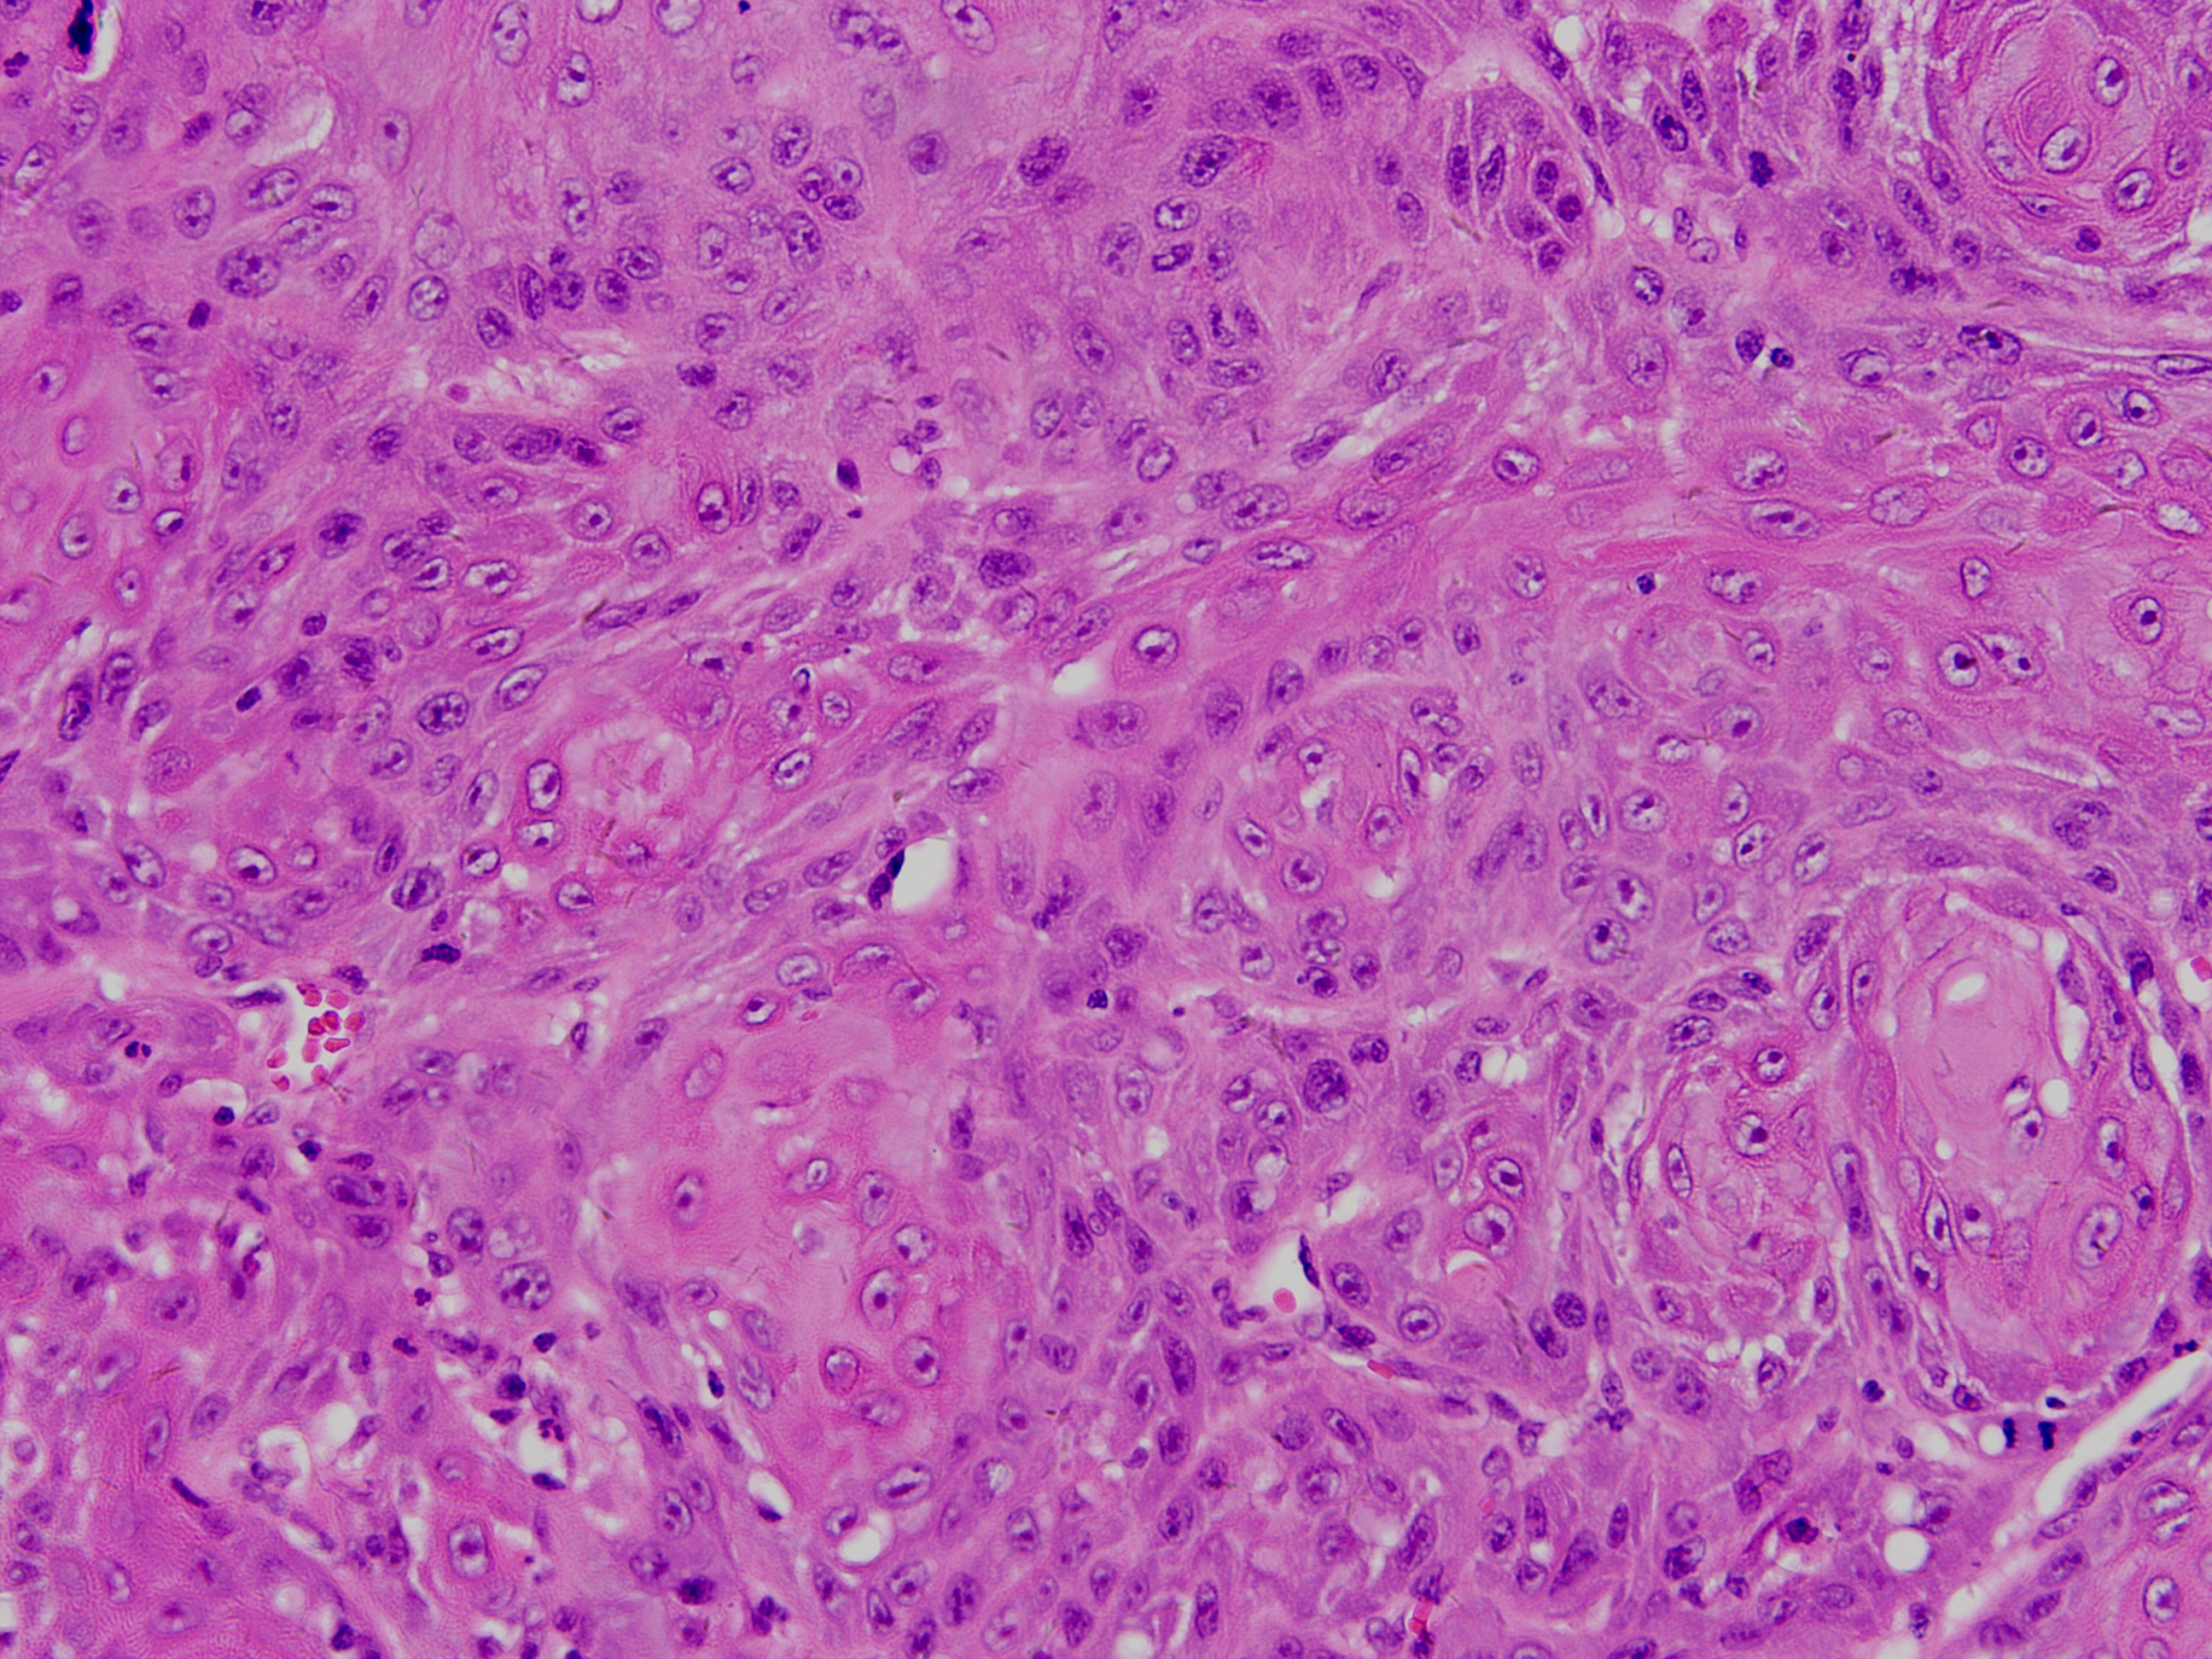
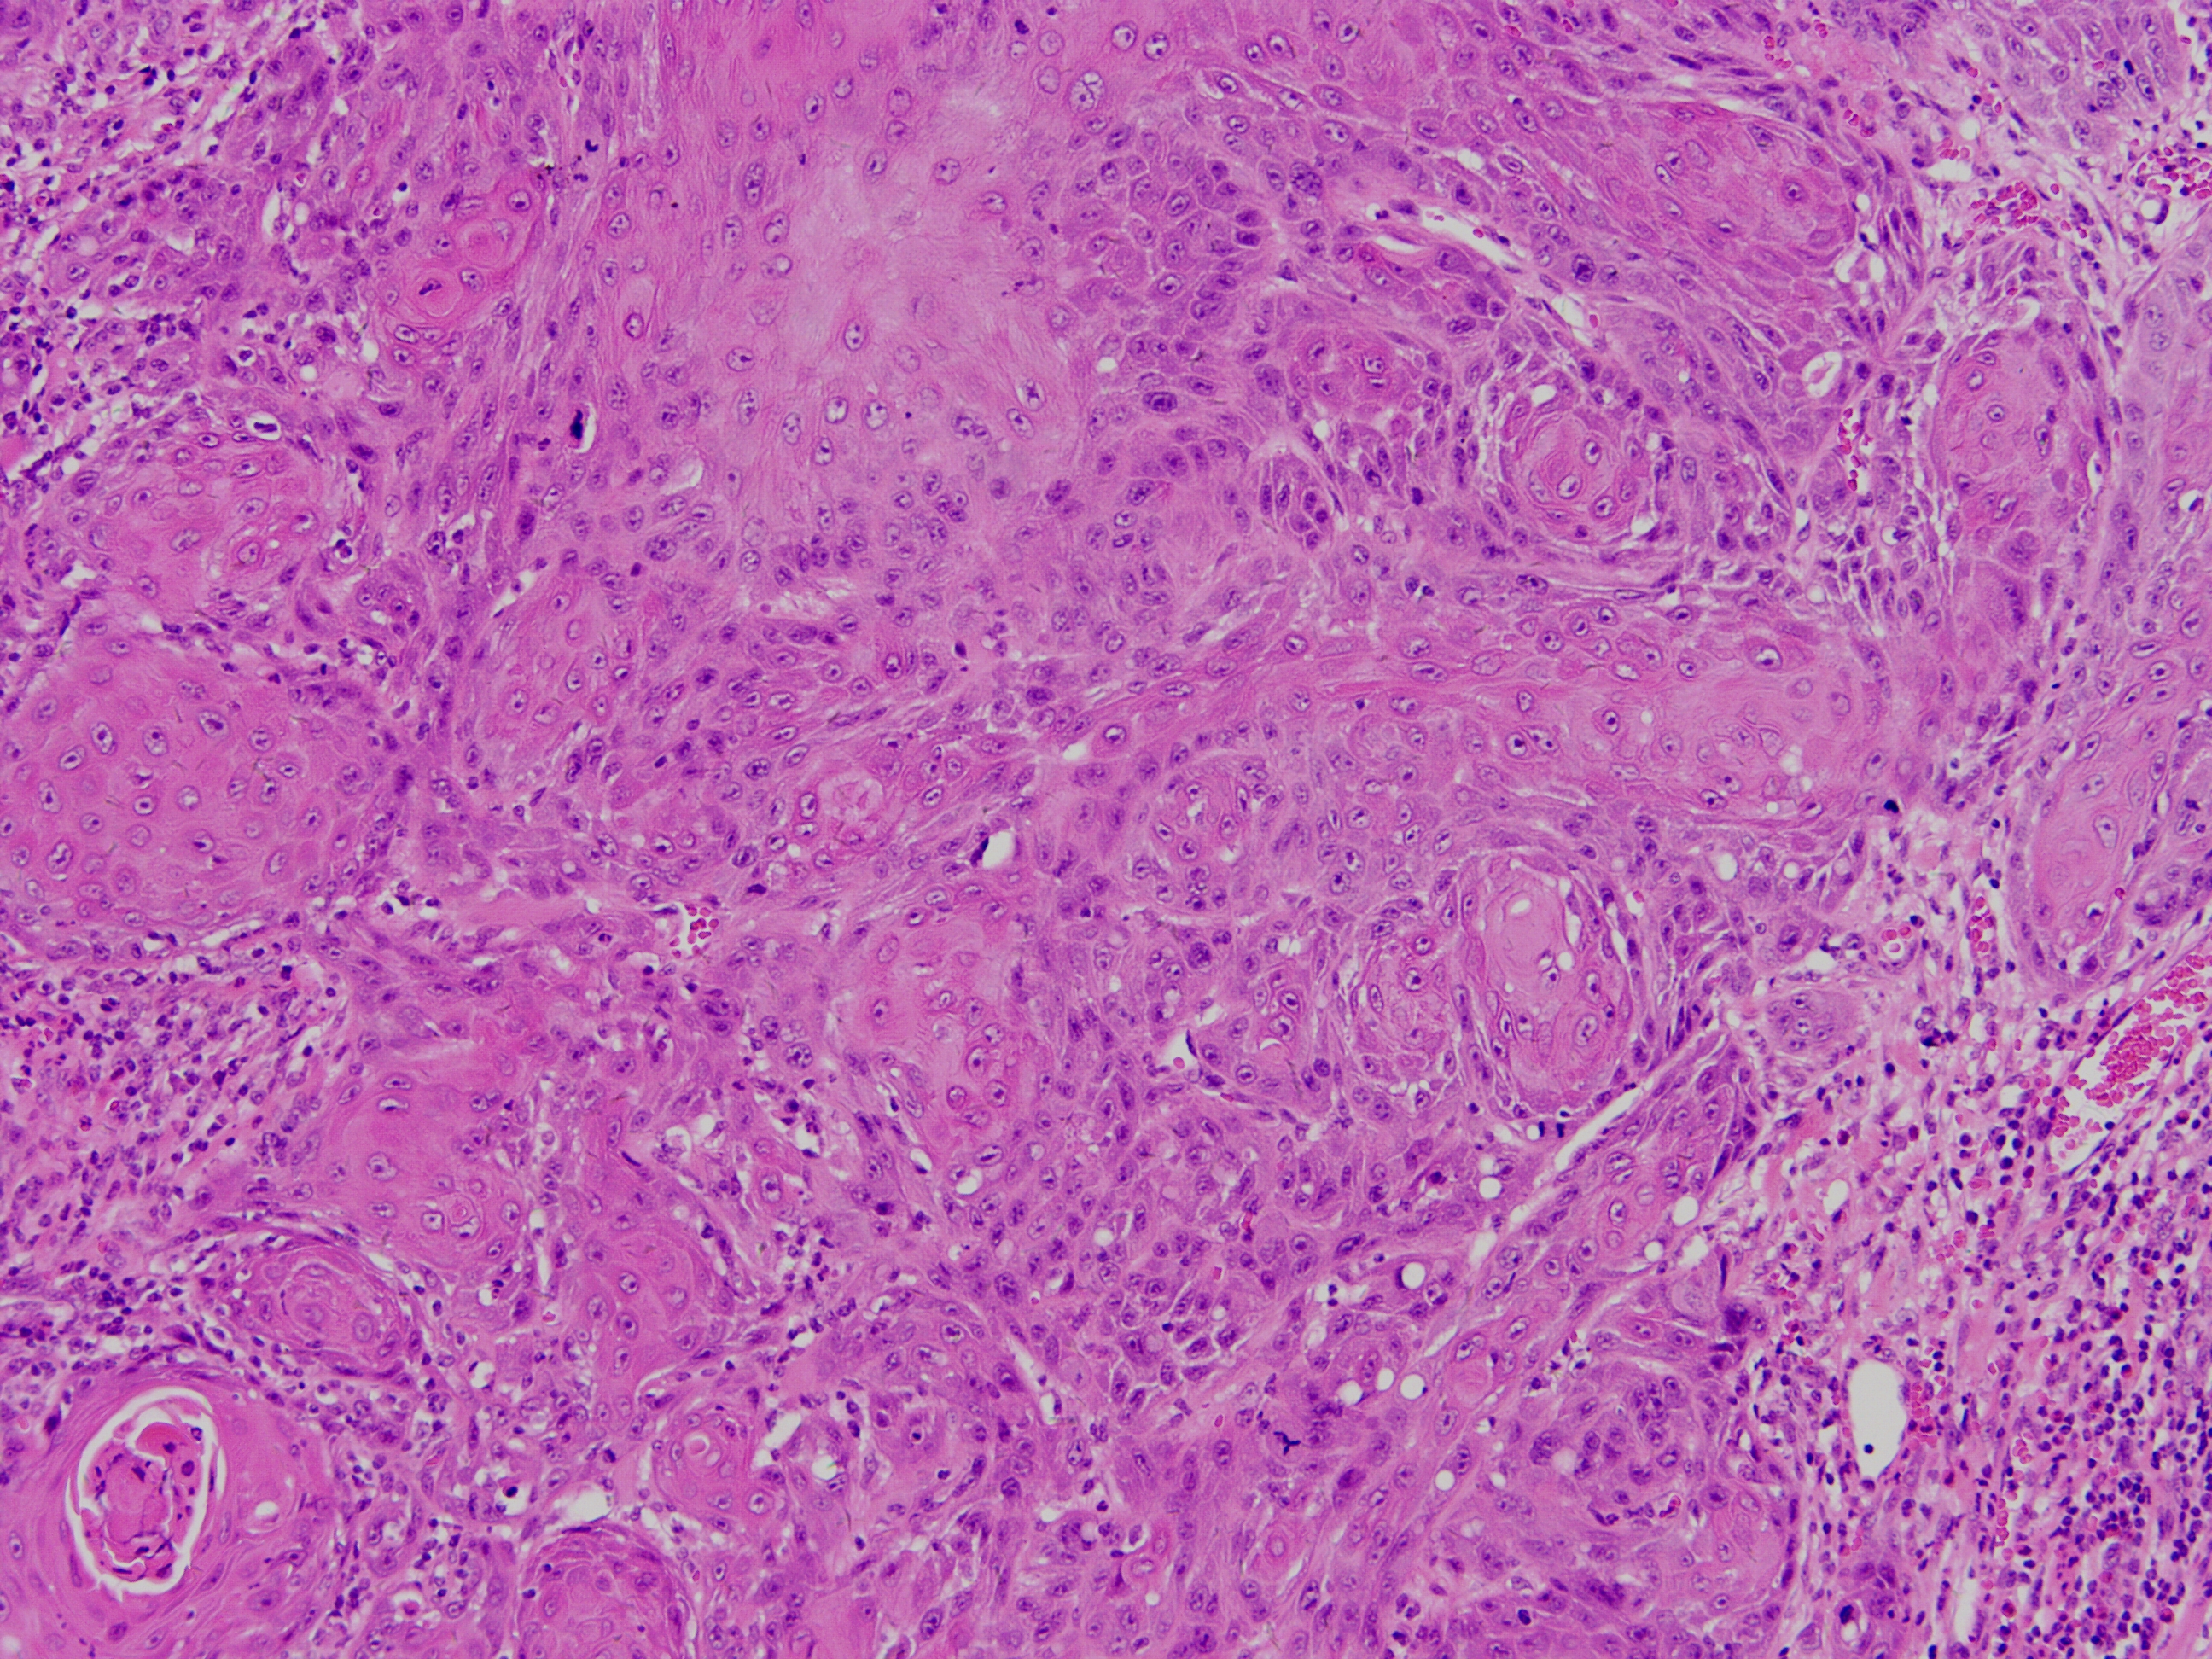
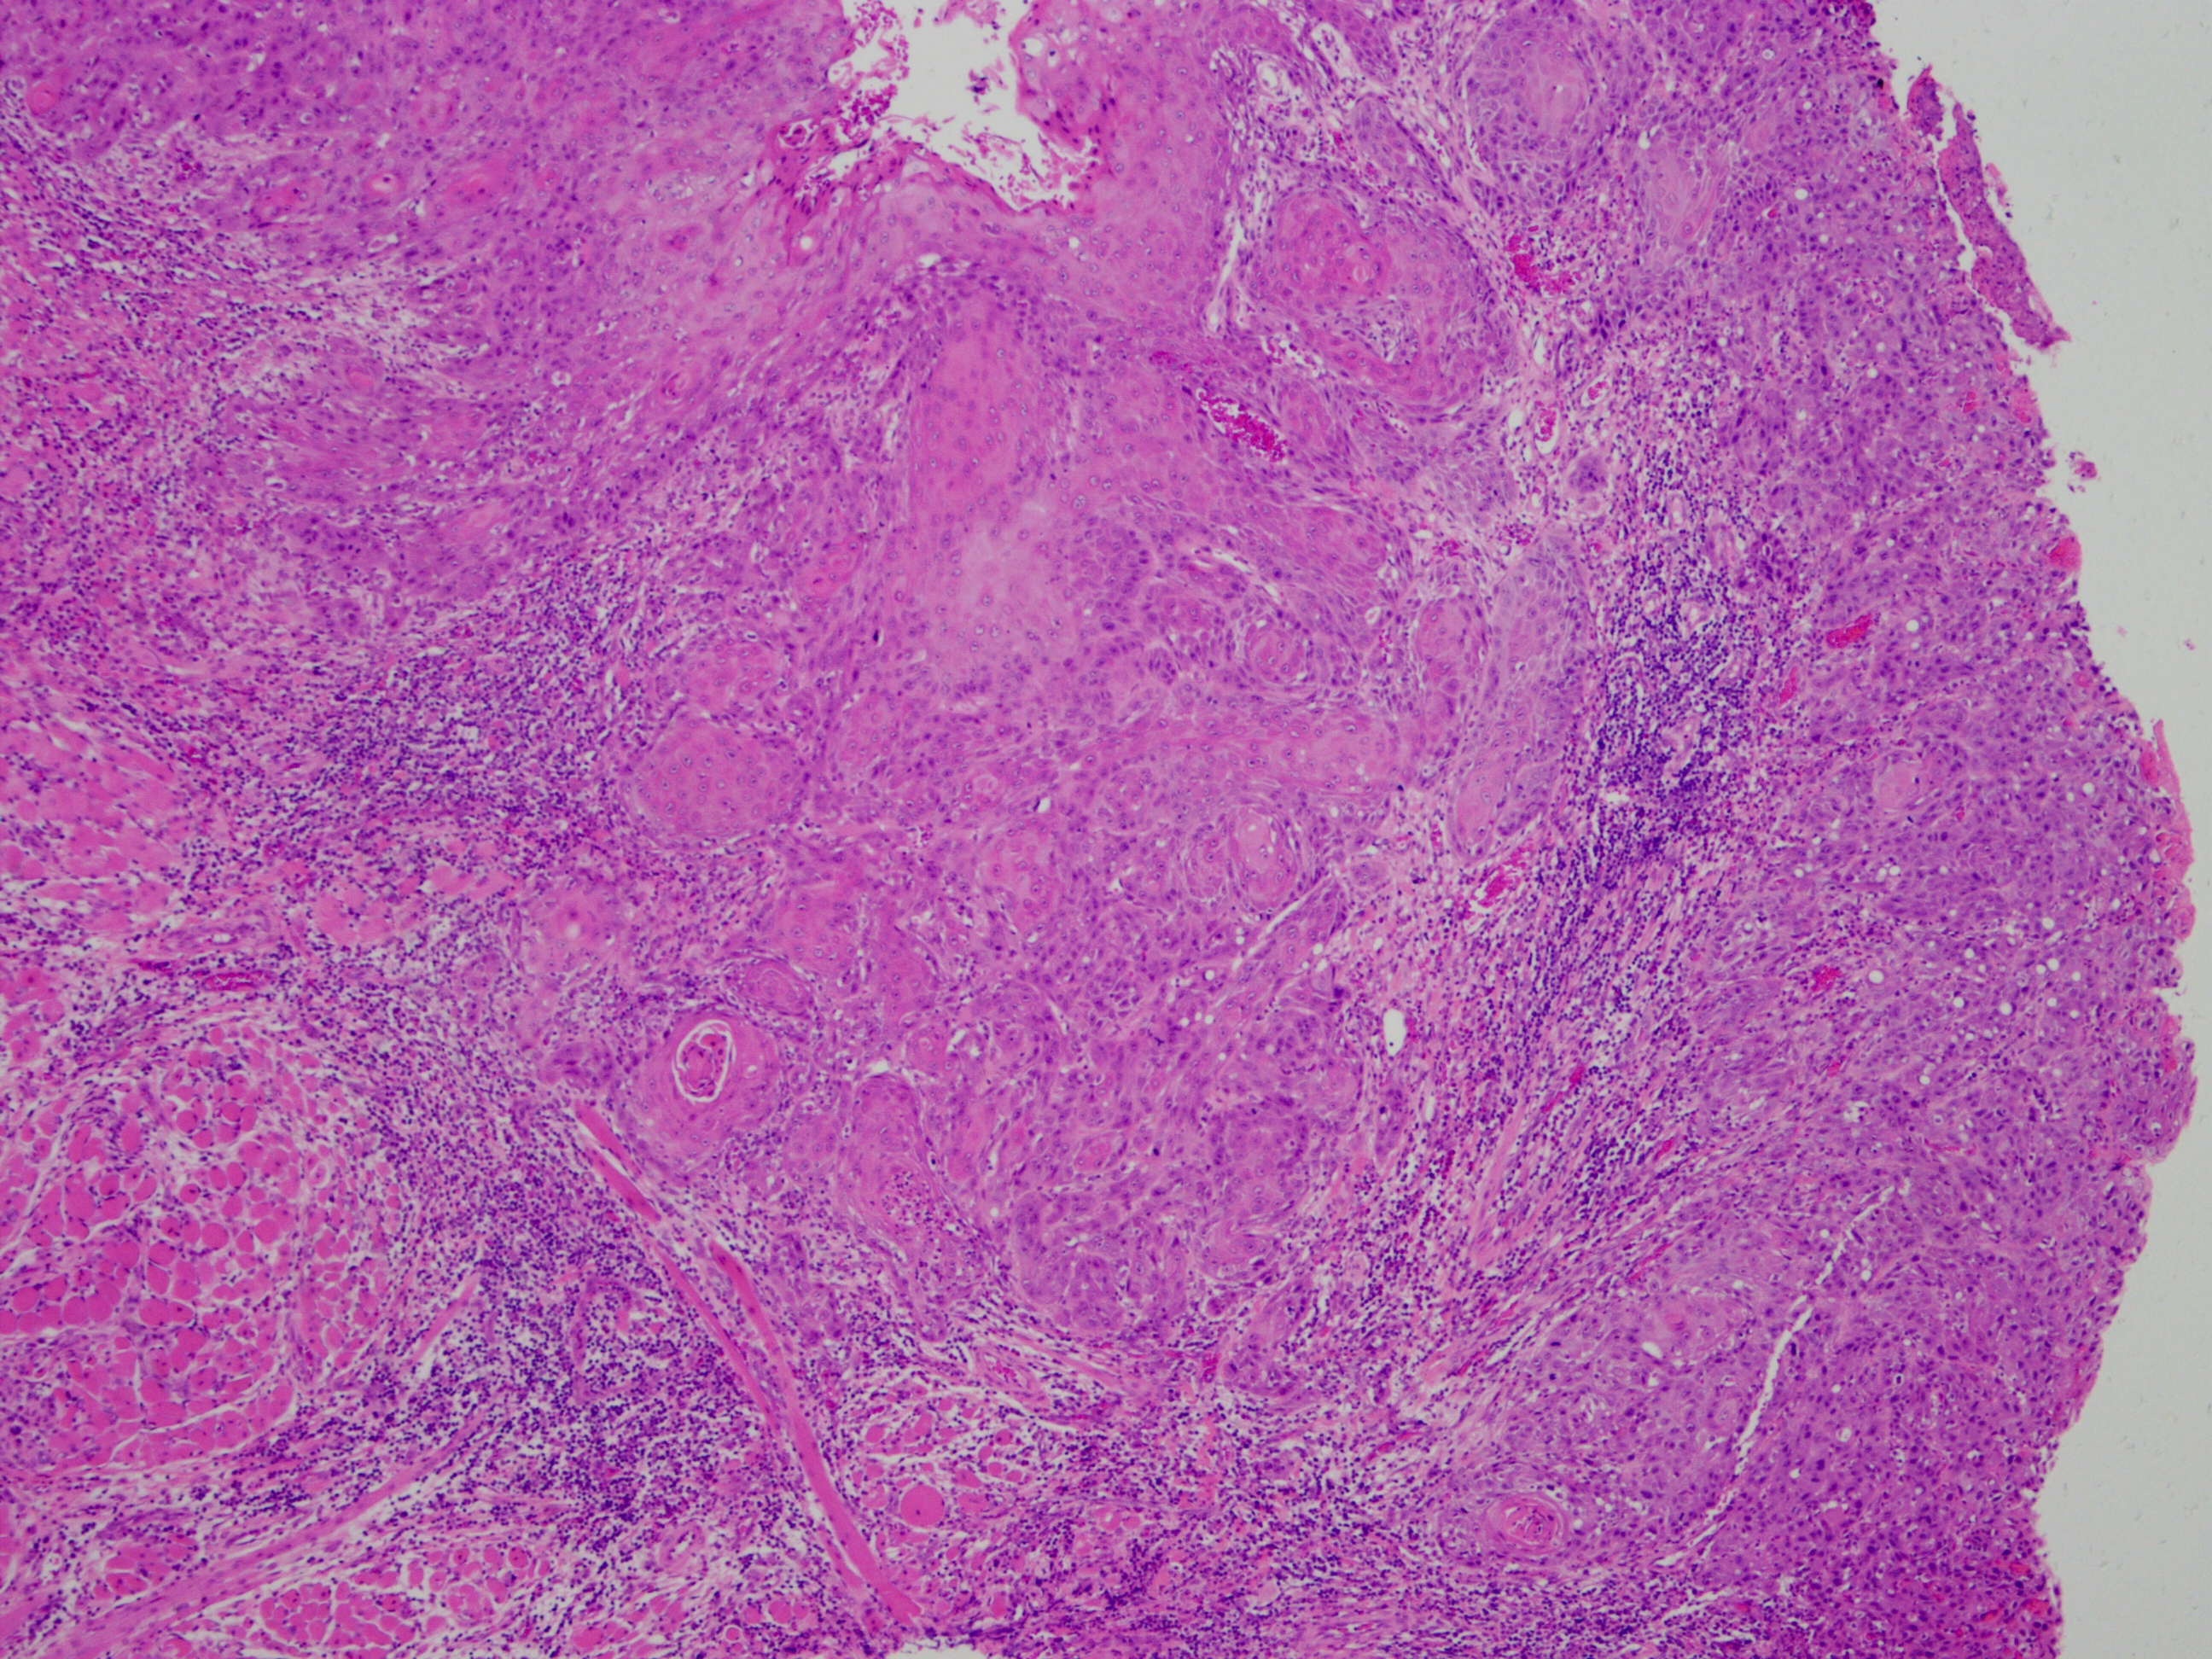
Paraffin section from the tongue, H&E: three views of one area from the core of the tumor at original magnifications of x200, x100 and x40, in that order.
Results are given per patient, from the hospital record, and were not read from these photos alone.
The patient's tumor was reported as squamous cell carcinoma (SCC), moderately differentiated. Recorded findings include lymph node metastasis. There is no record of vascular invasion or perineural invasion (PNI). The resection margin was recorded as negative.